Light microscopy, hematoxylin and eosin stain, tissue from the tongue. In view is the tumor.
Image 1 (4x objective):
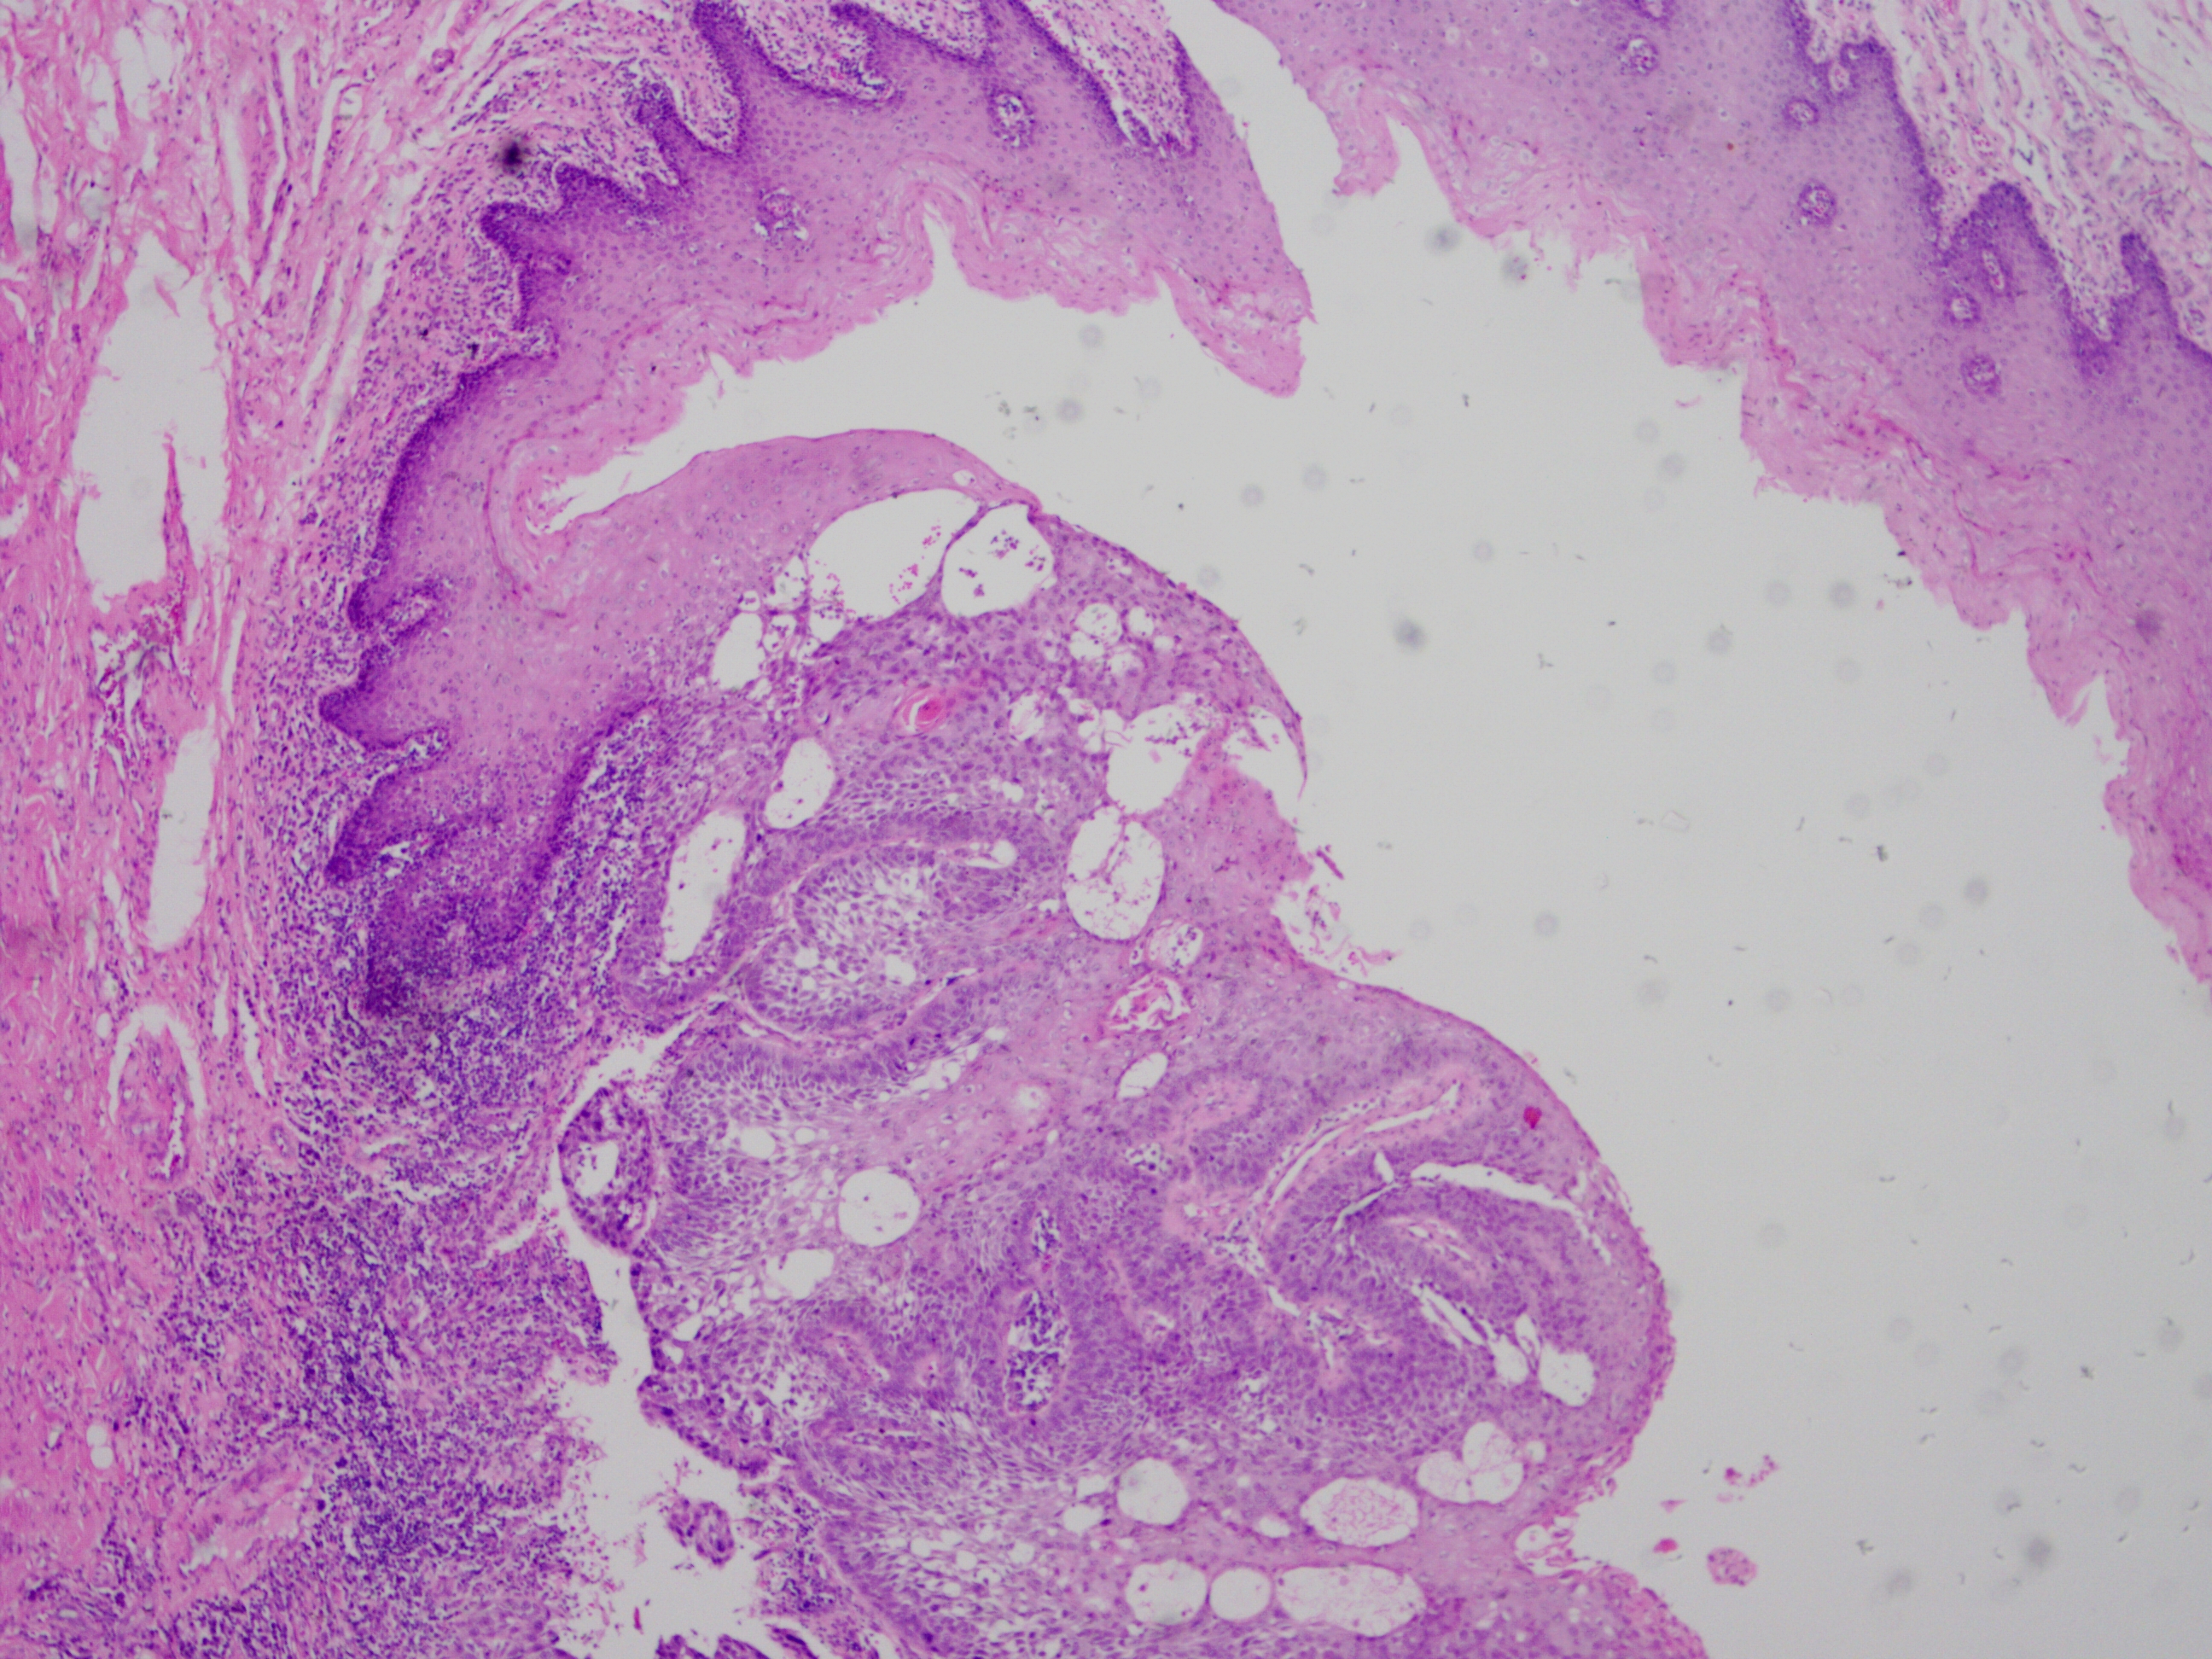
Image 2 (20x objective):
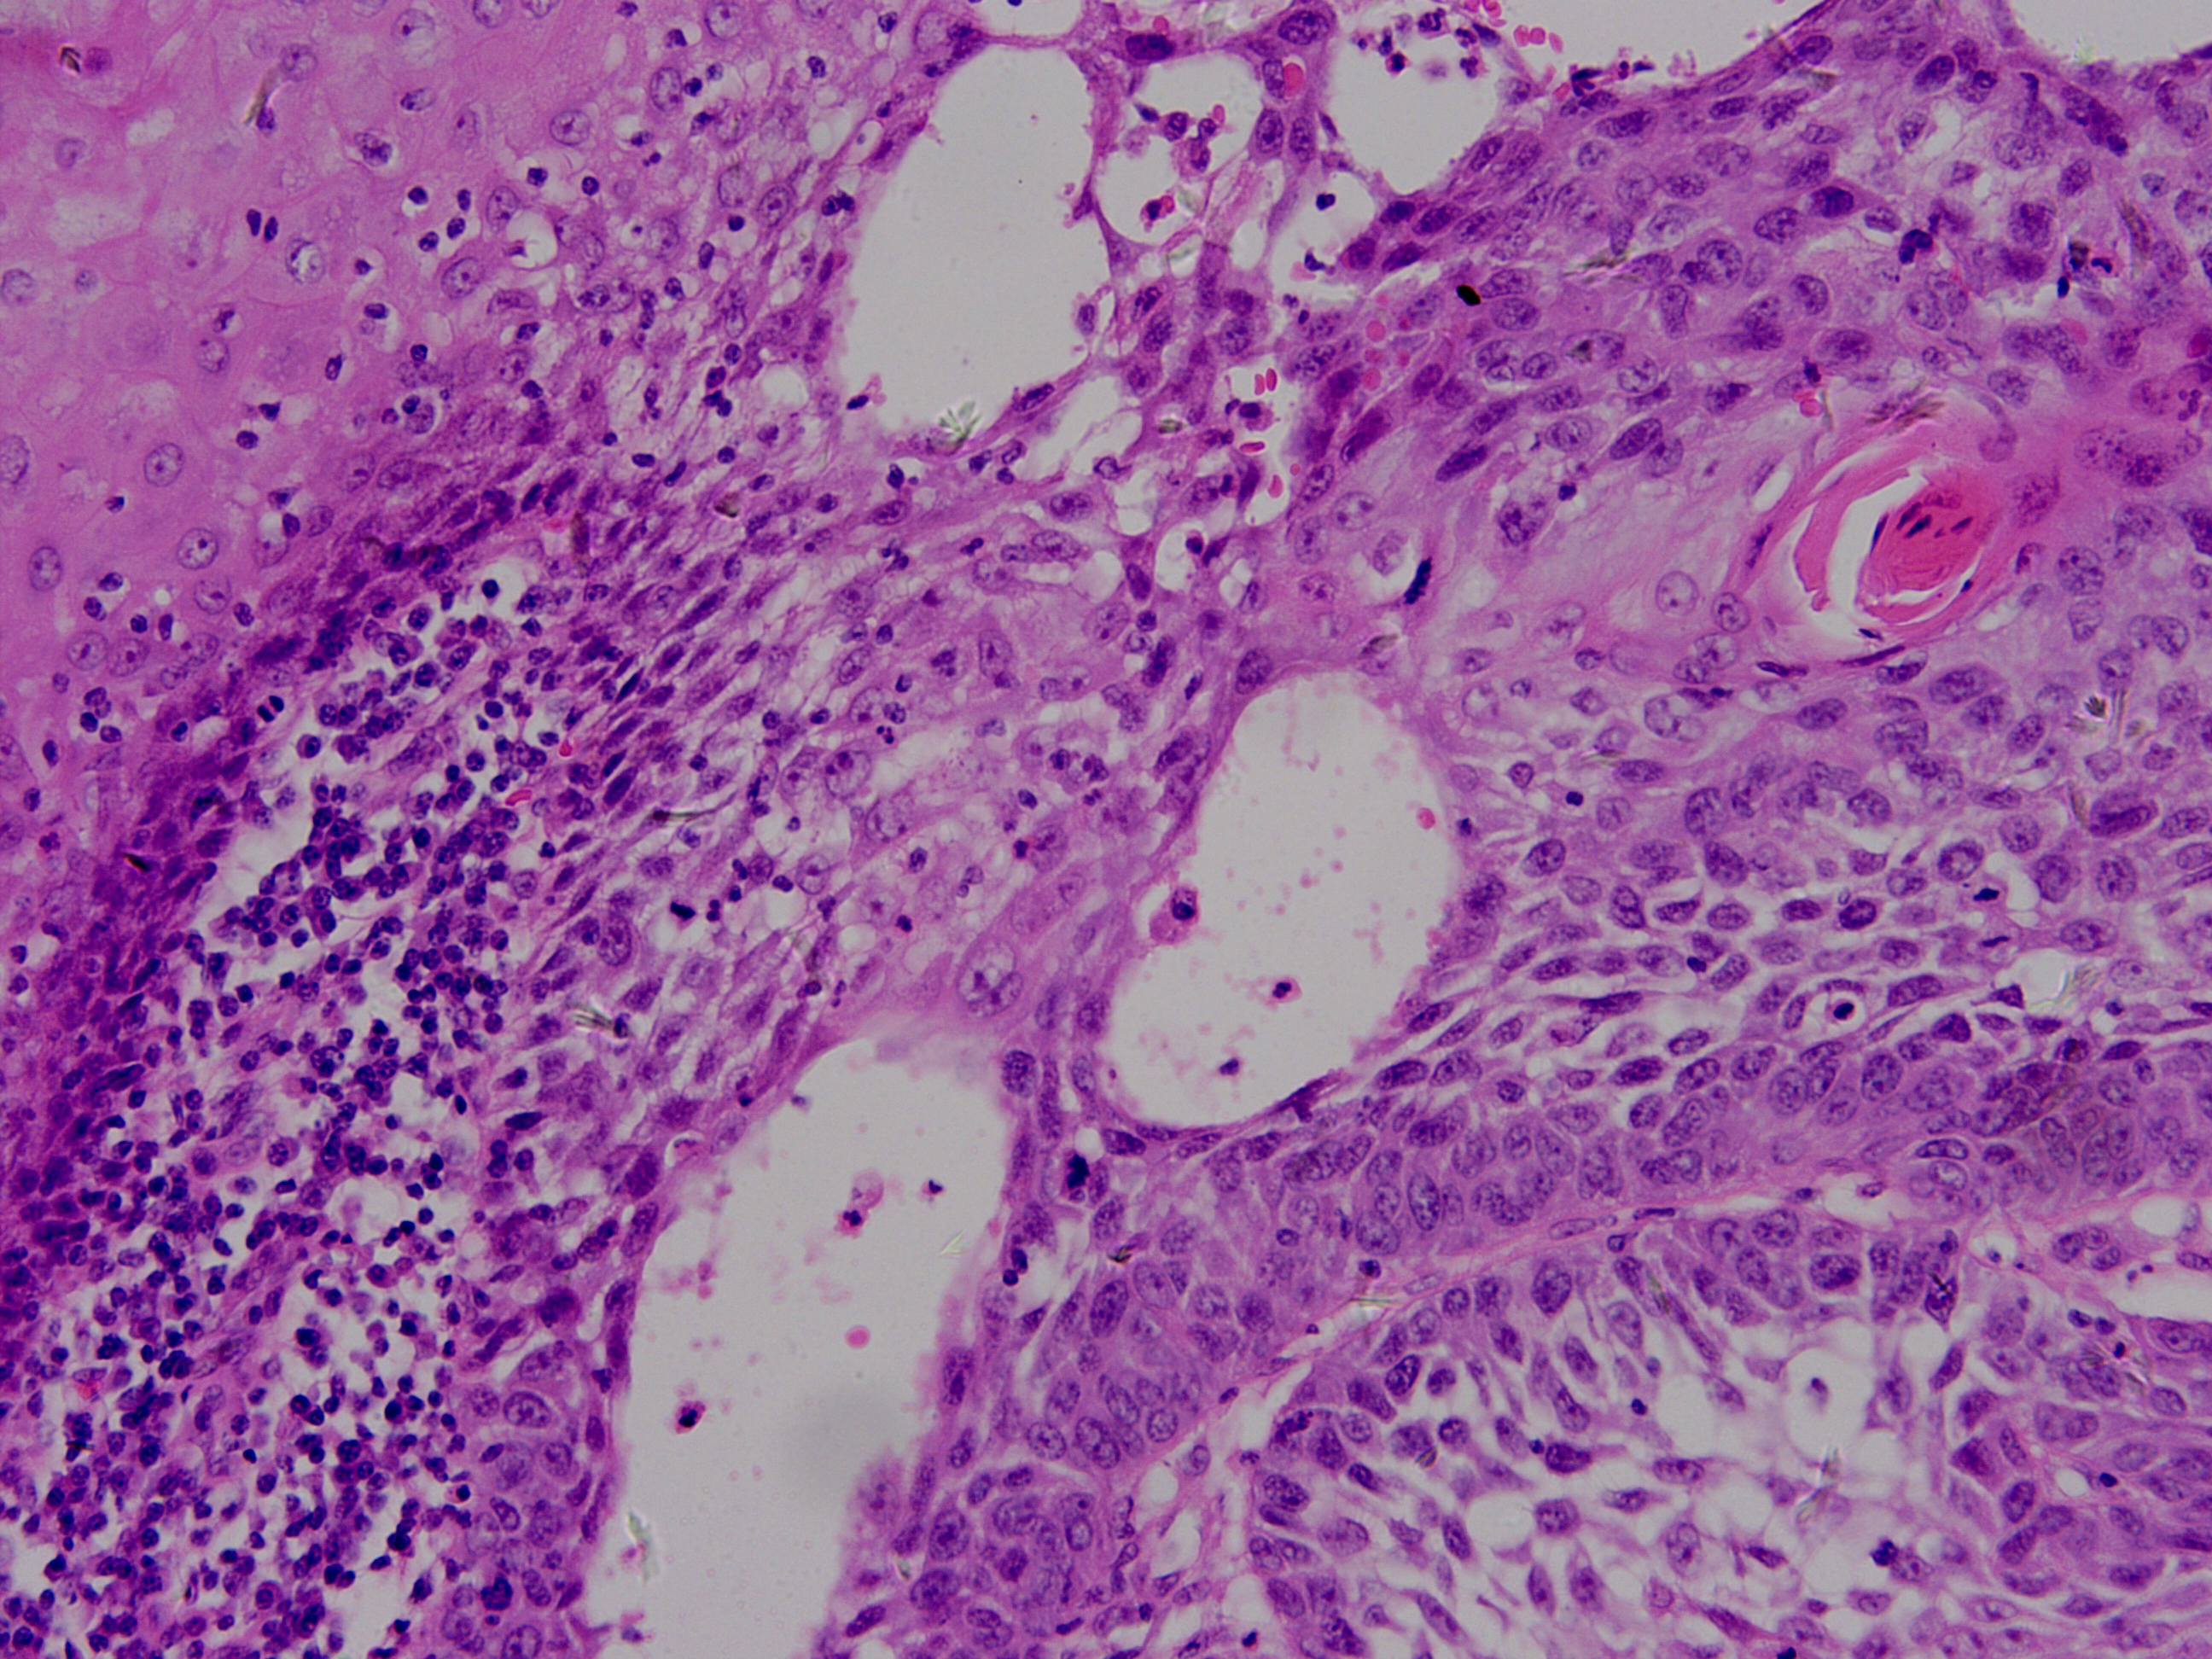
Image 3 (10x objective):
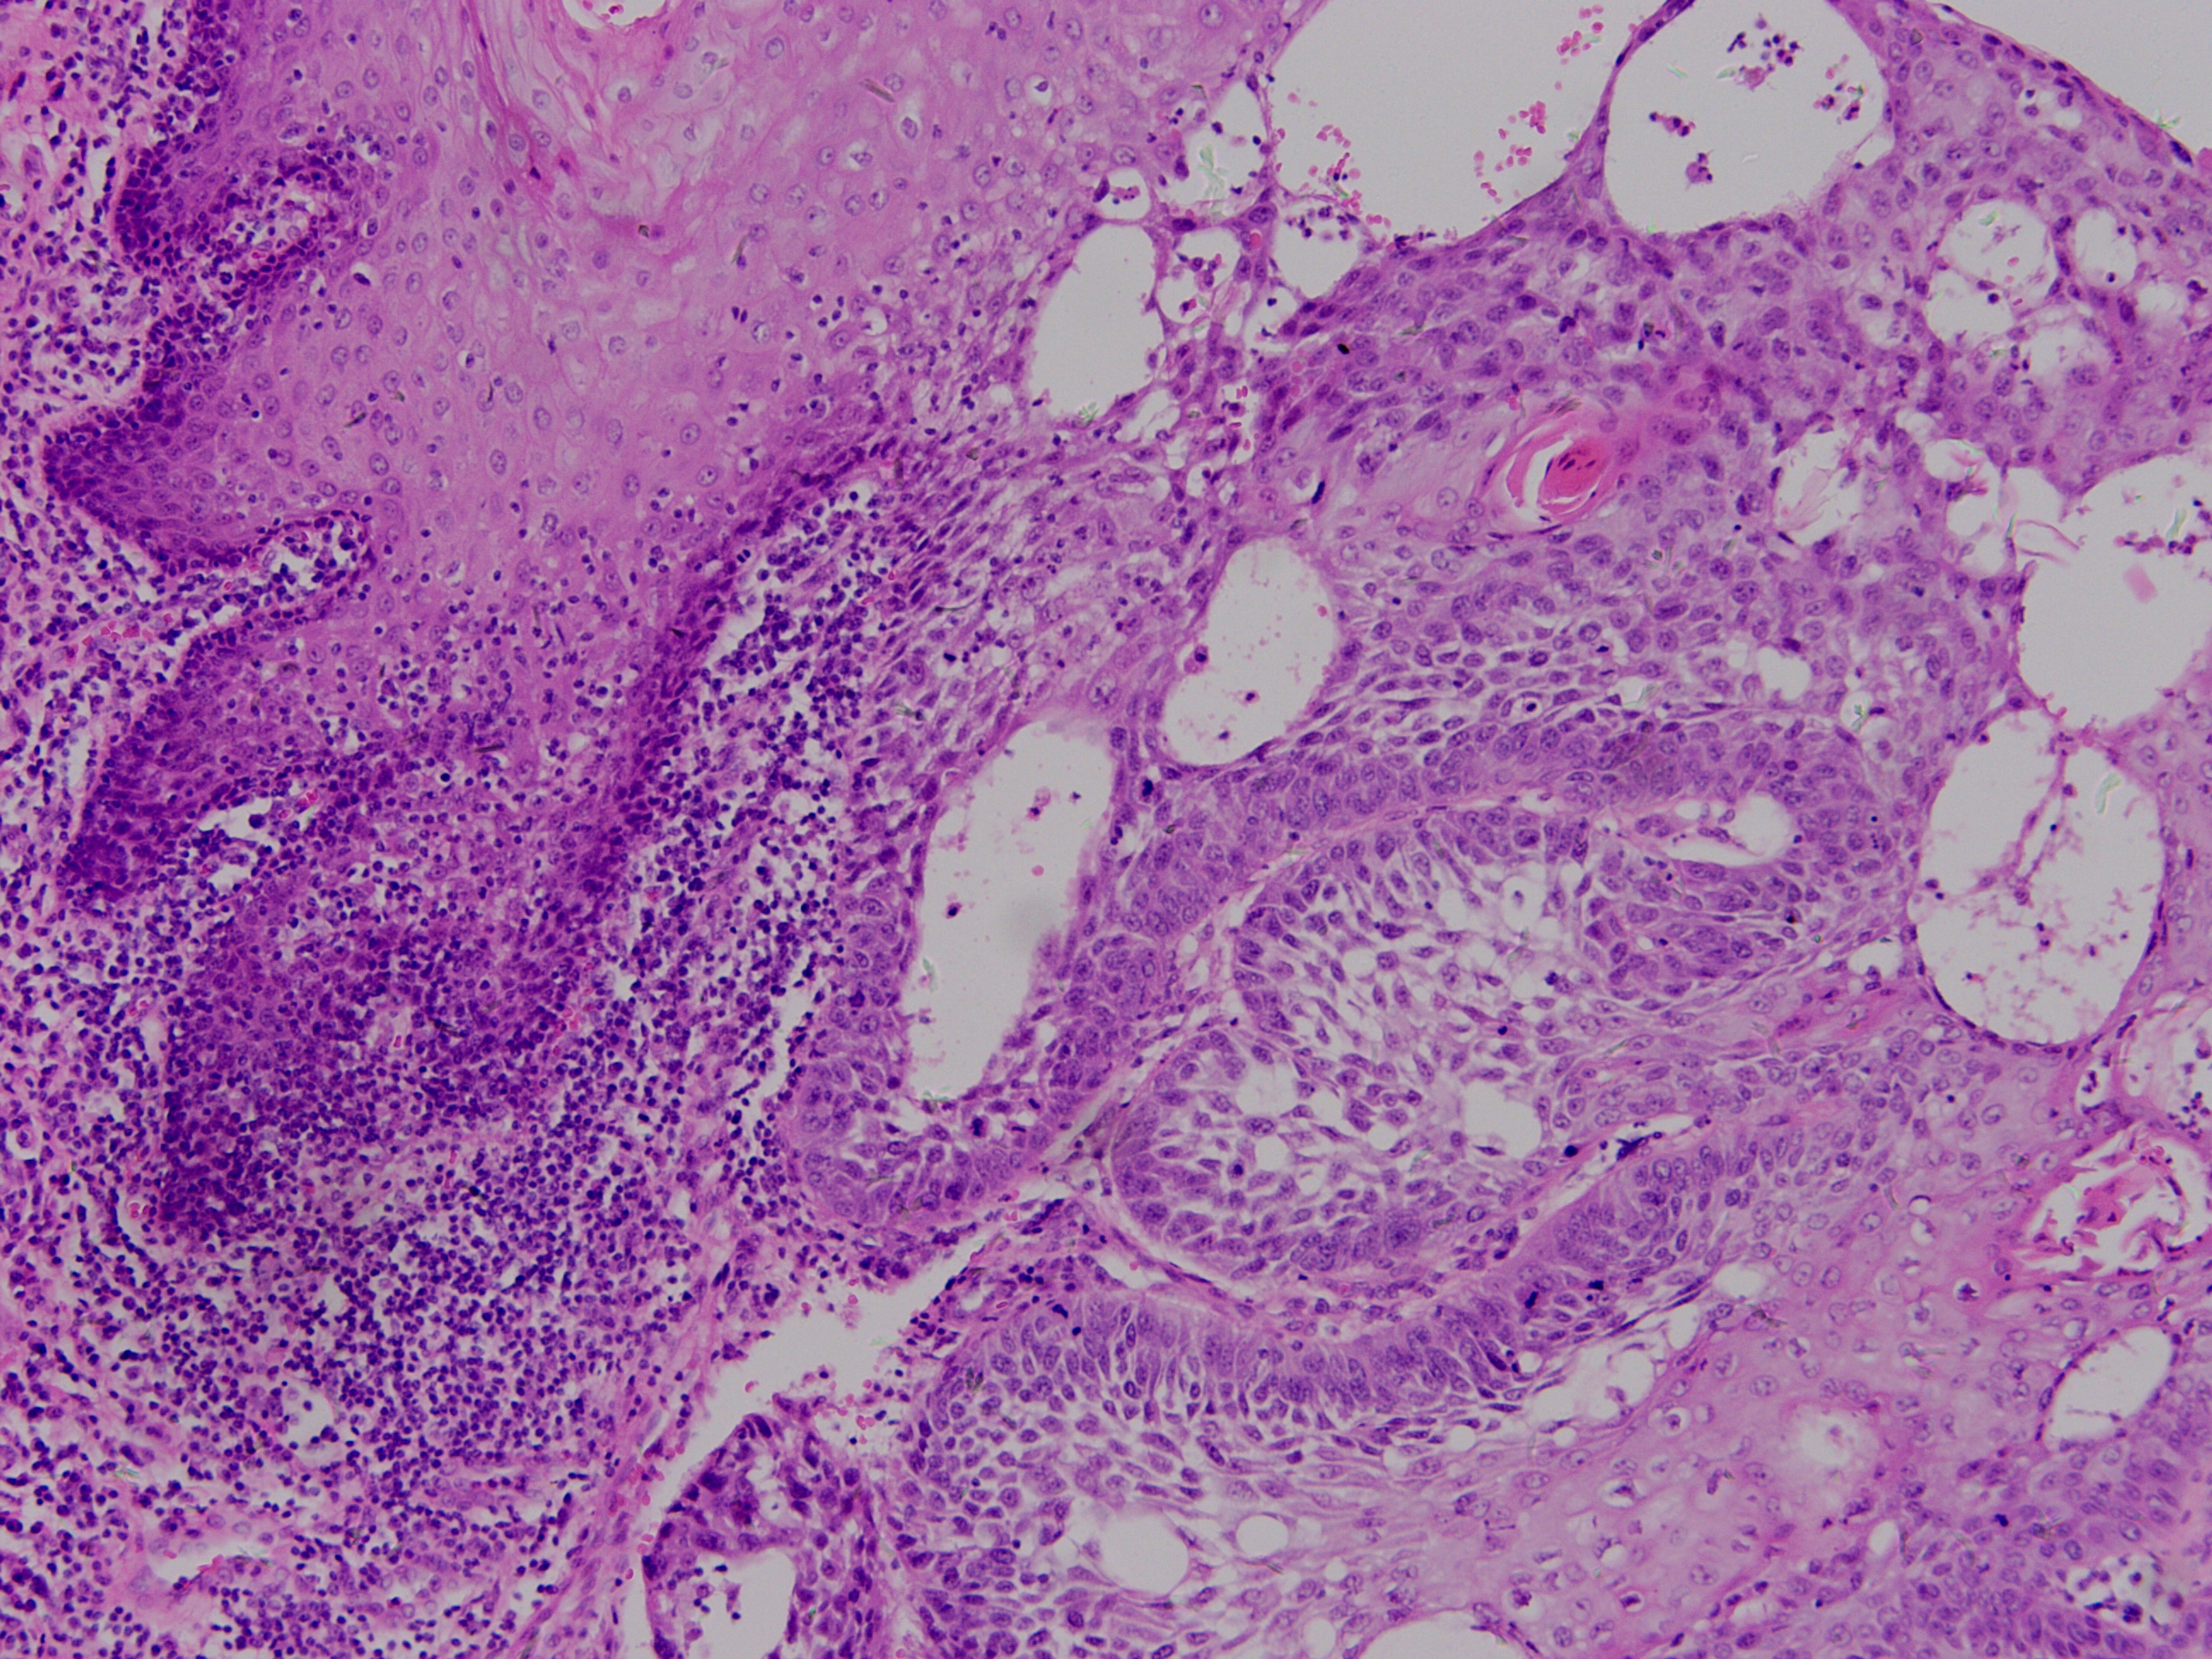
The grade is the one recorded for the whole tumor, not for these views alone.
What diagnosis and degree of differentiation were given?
Oral squamous cell carcinoma, moderately differentiated.